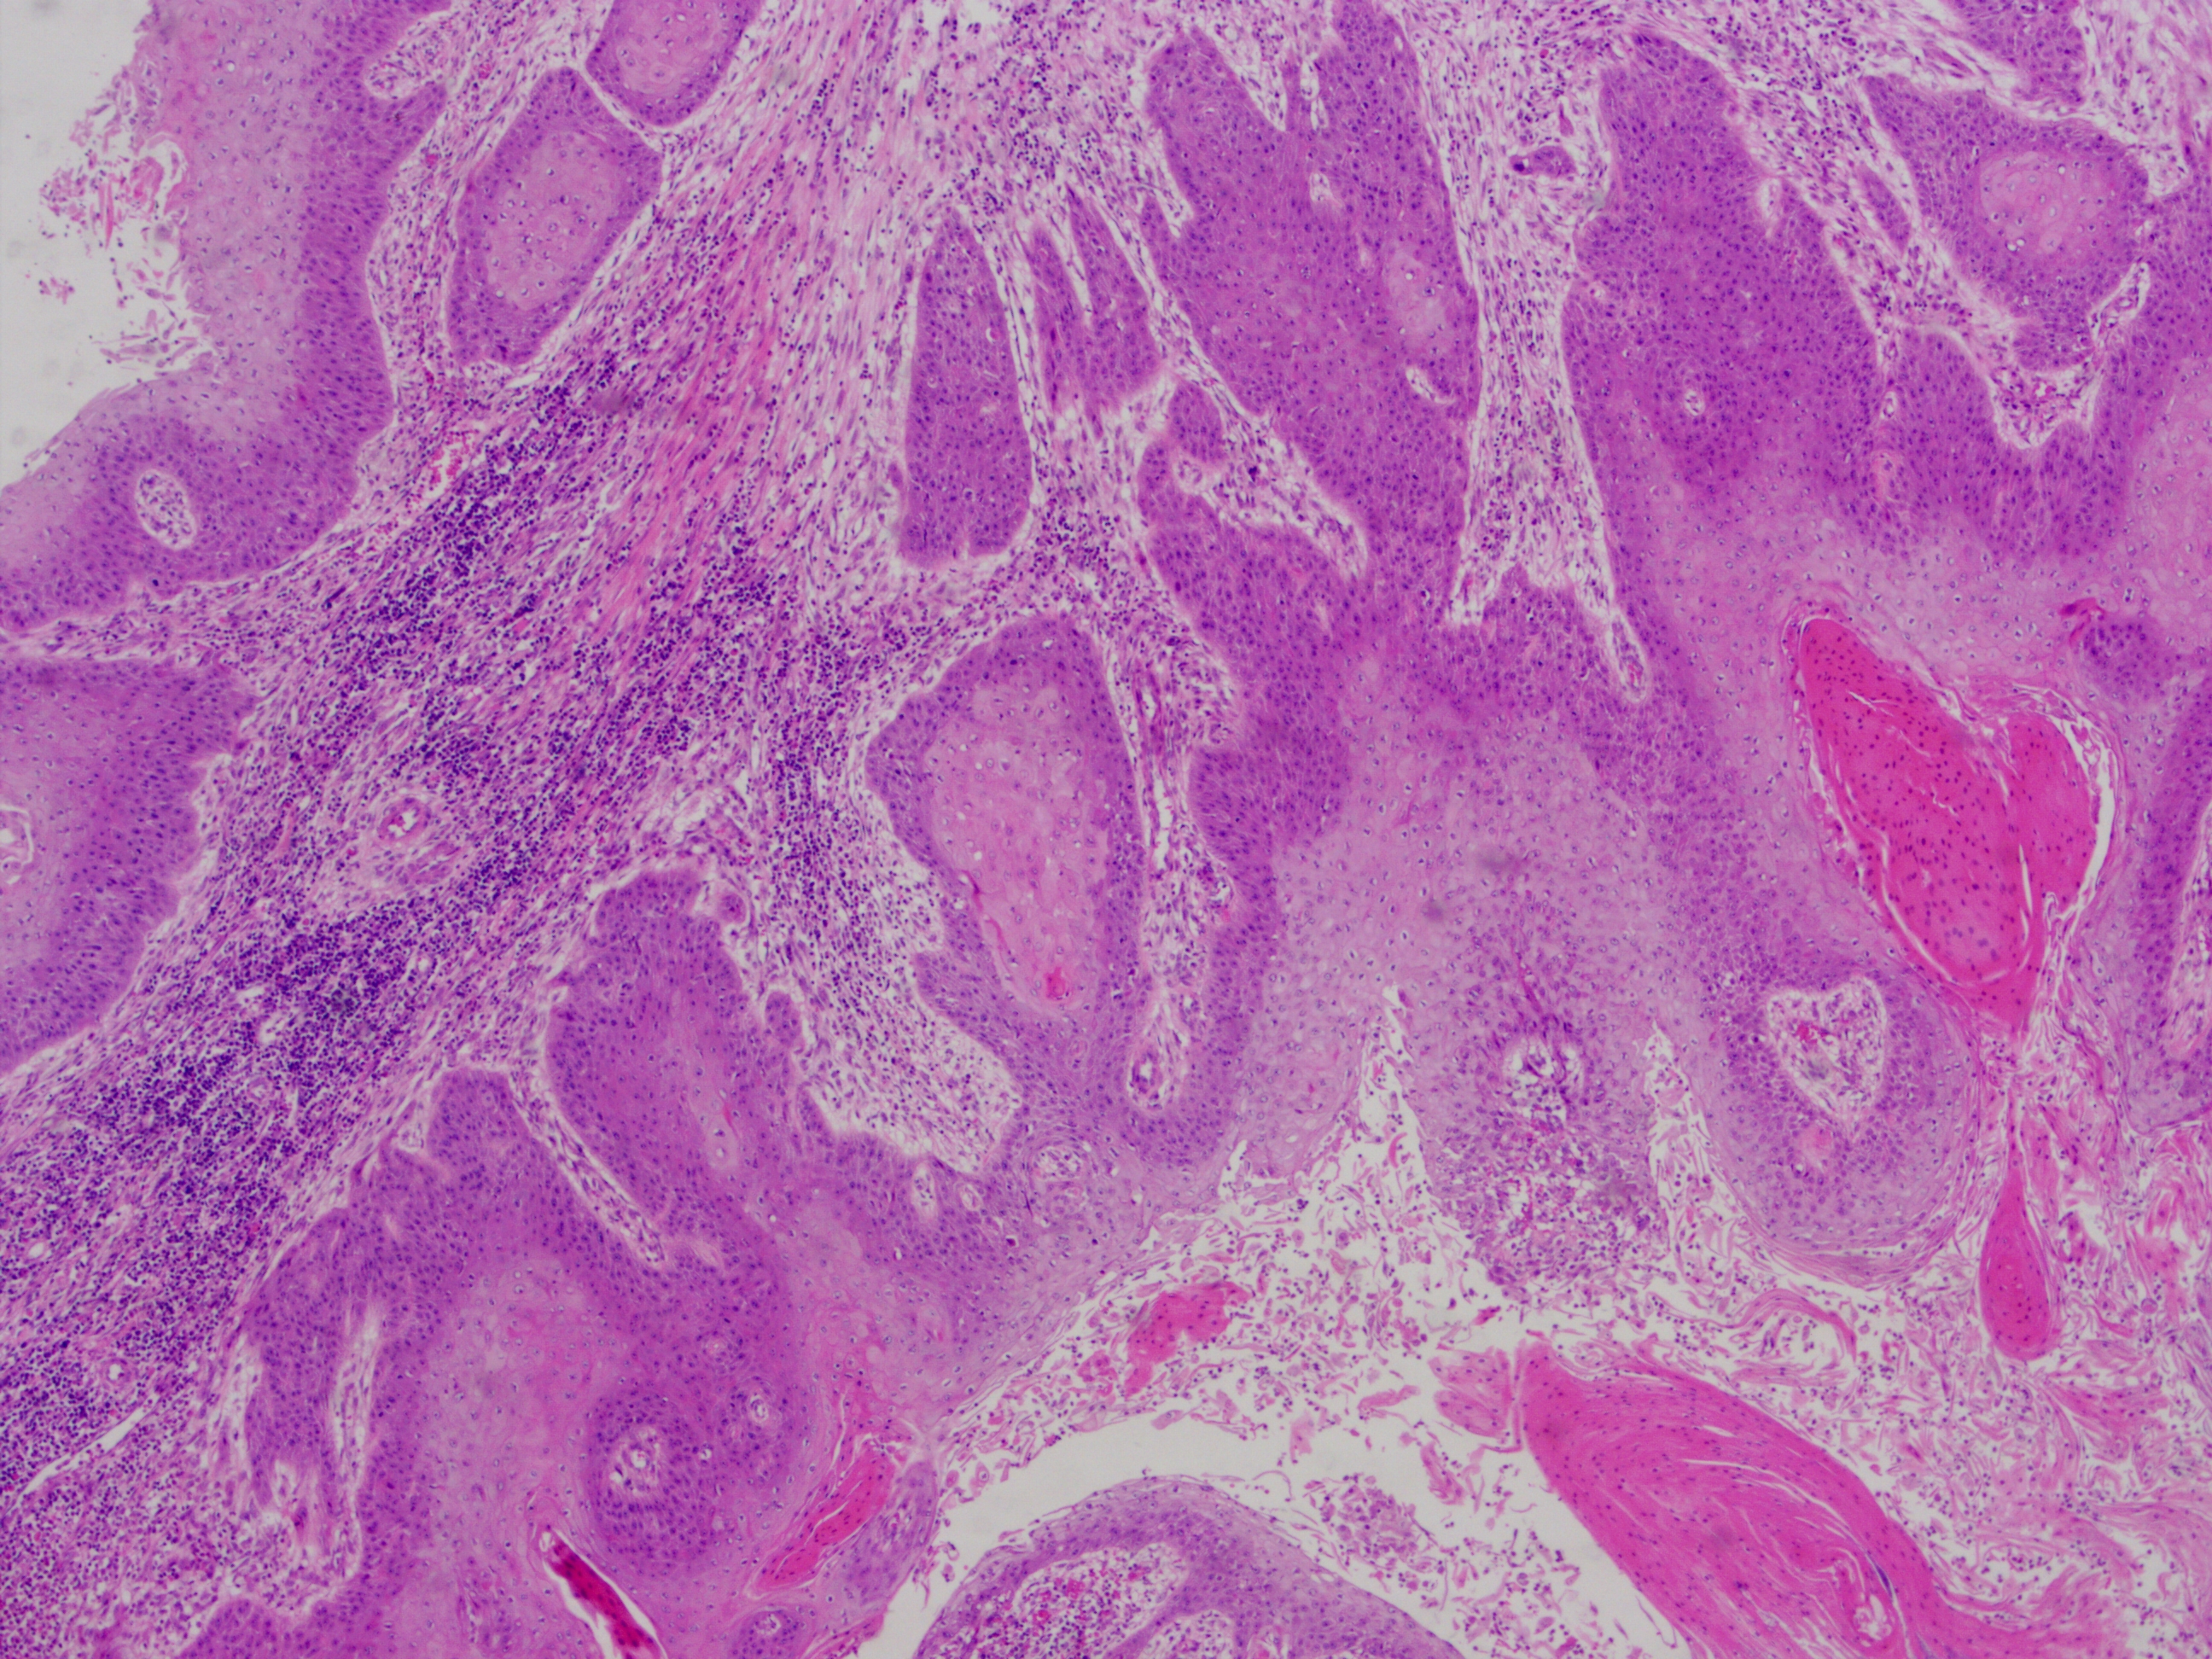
View 1: 4× objective.
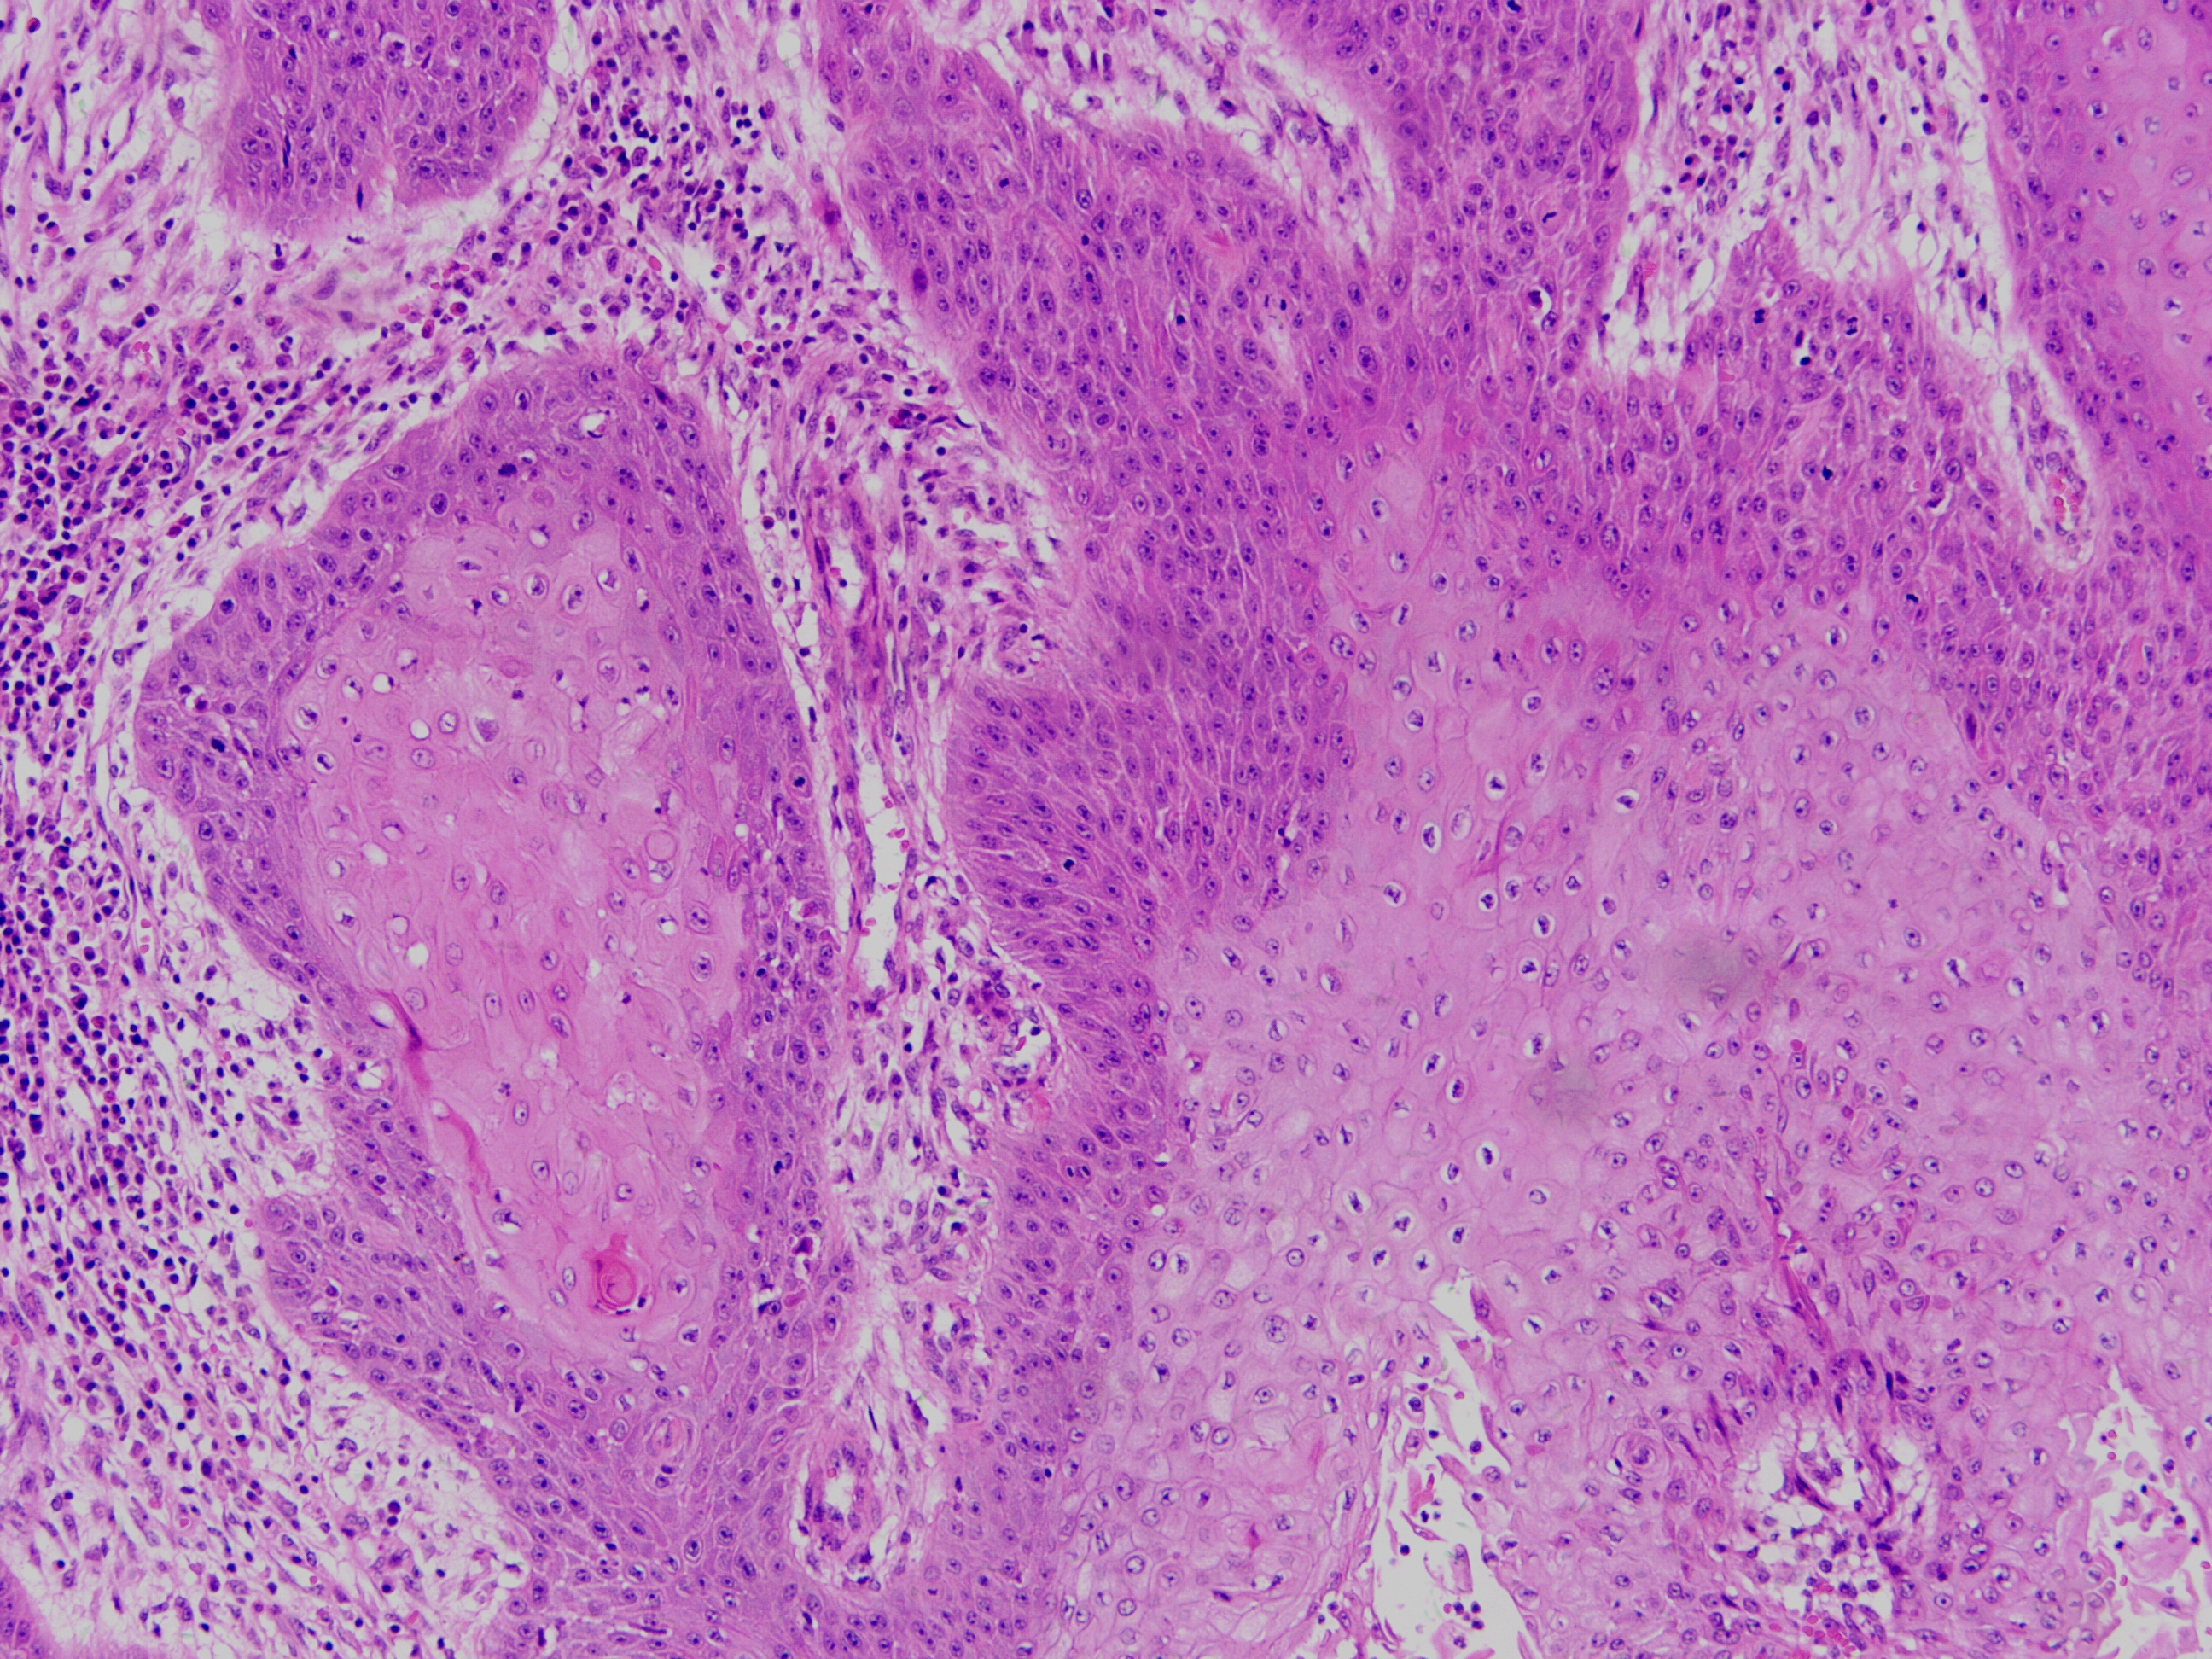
View 2: 10× objective.
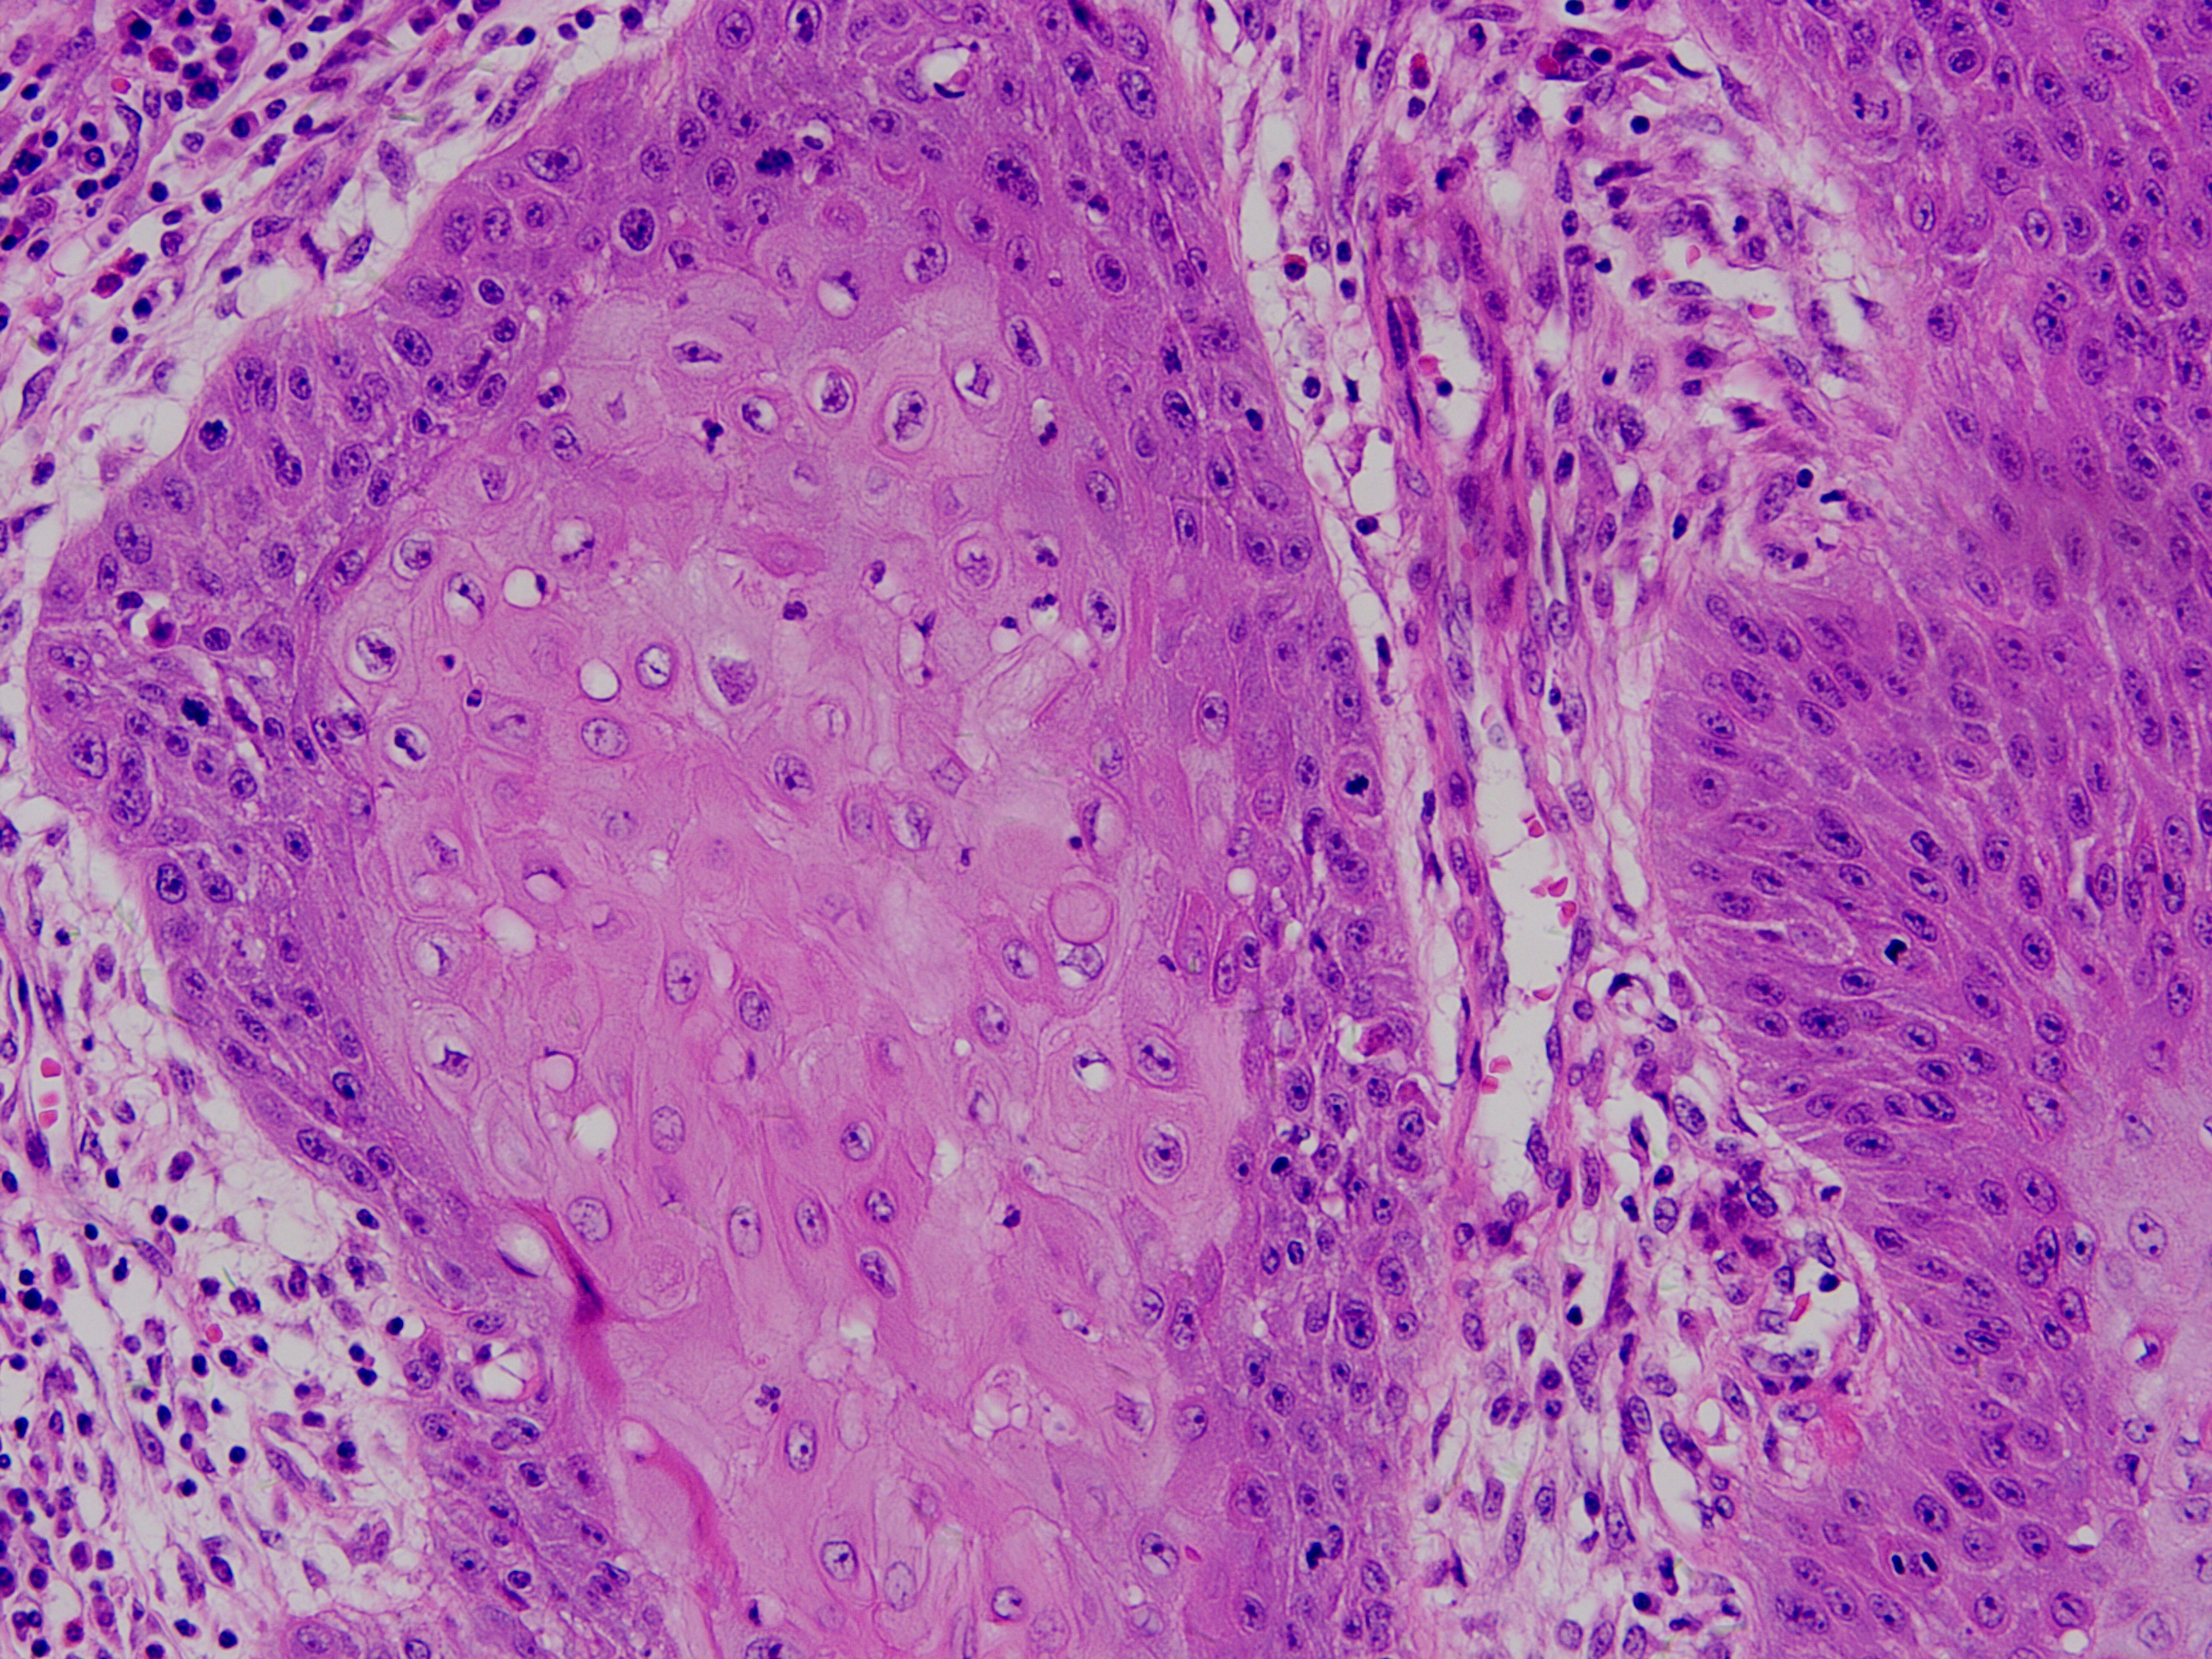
View 3: 20× objective.
Histology of a lesion of the gingiva or jaw (H&E). The pathologist photographed the tumor core.
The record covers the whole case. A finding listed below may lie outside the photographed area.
{"diagnosis": "oral squamous cell carcinoma", "differentiation": "well differentiated", "recorded_in_chart": {"vascular_invasion": false, "perineural_invasion": false, "lymph_node_metastasis": true, "resection_margin": "negative"}}